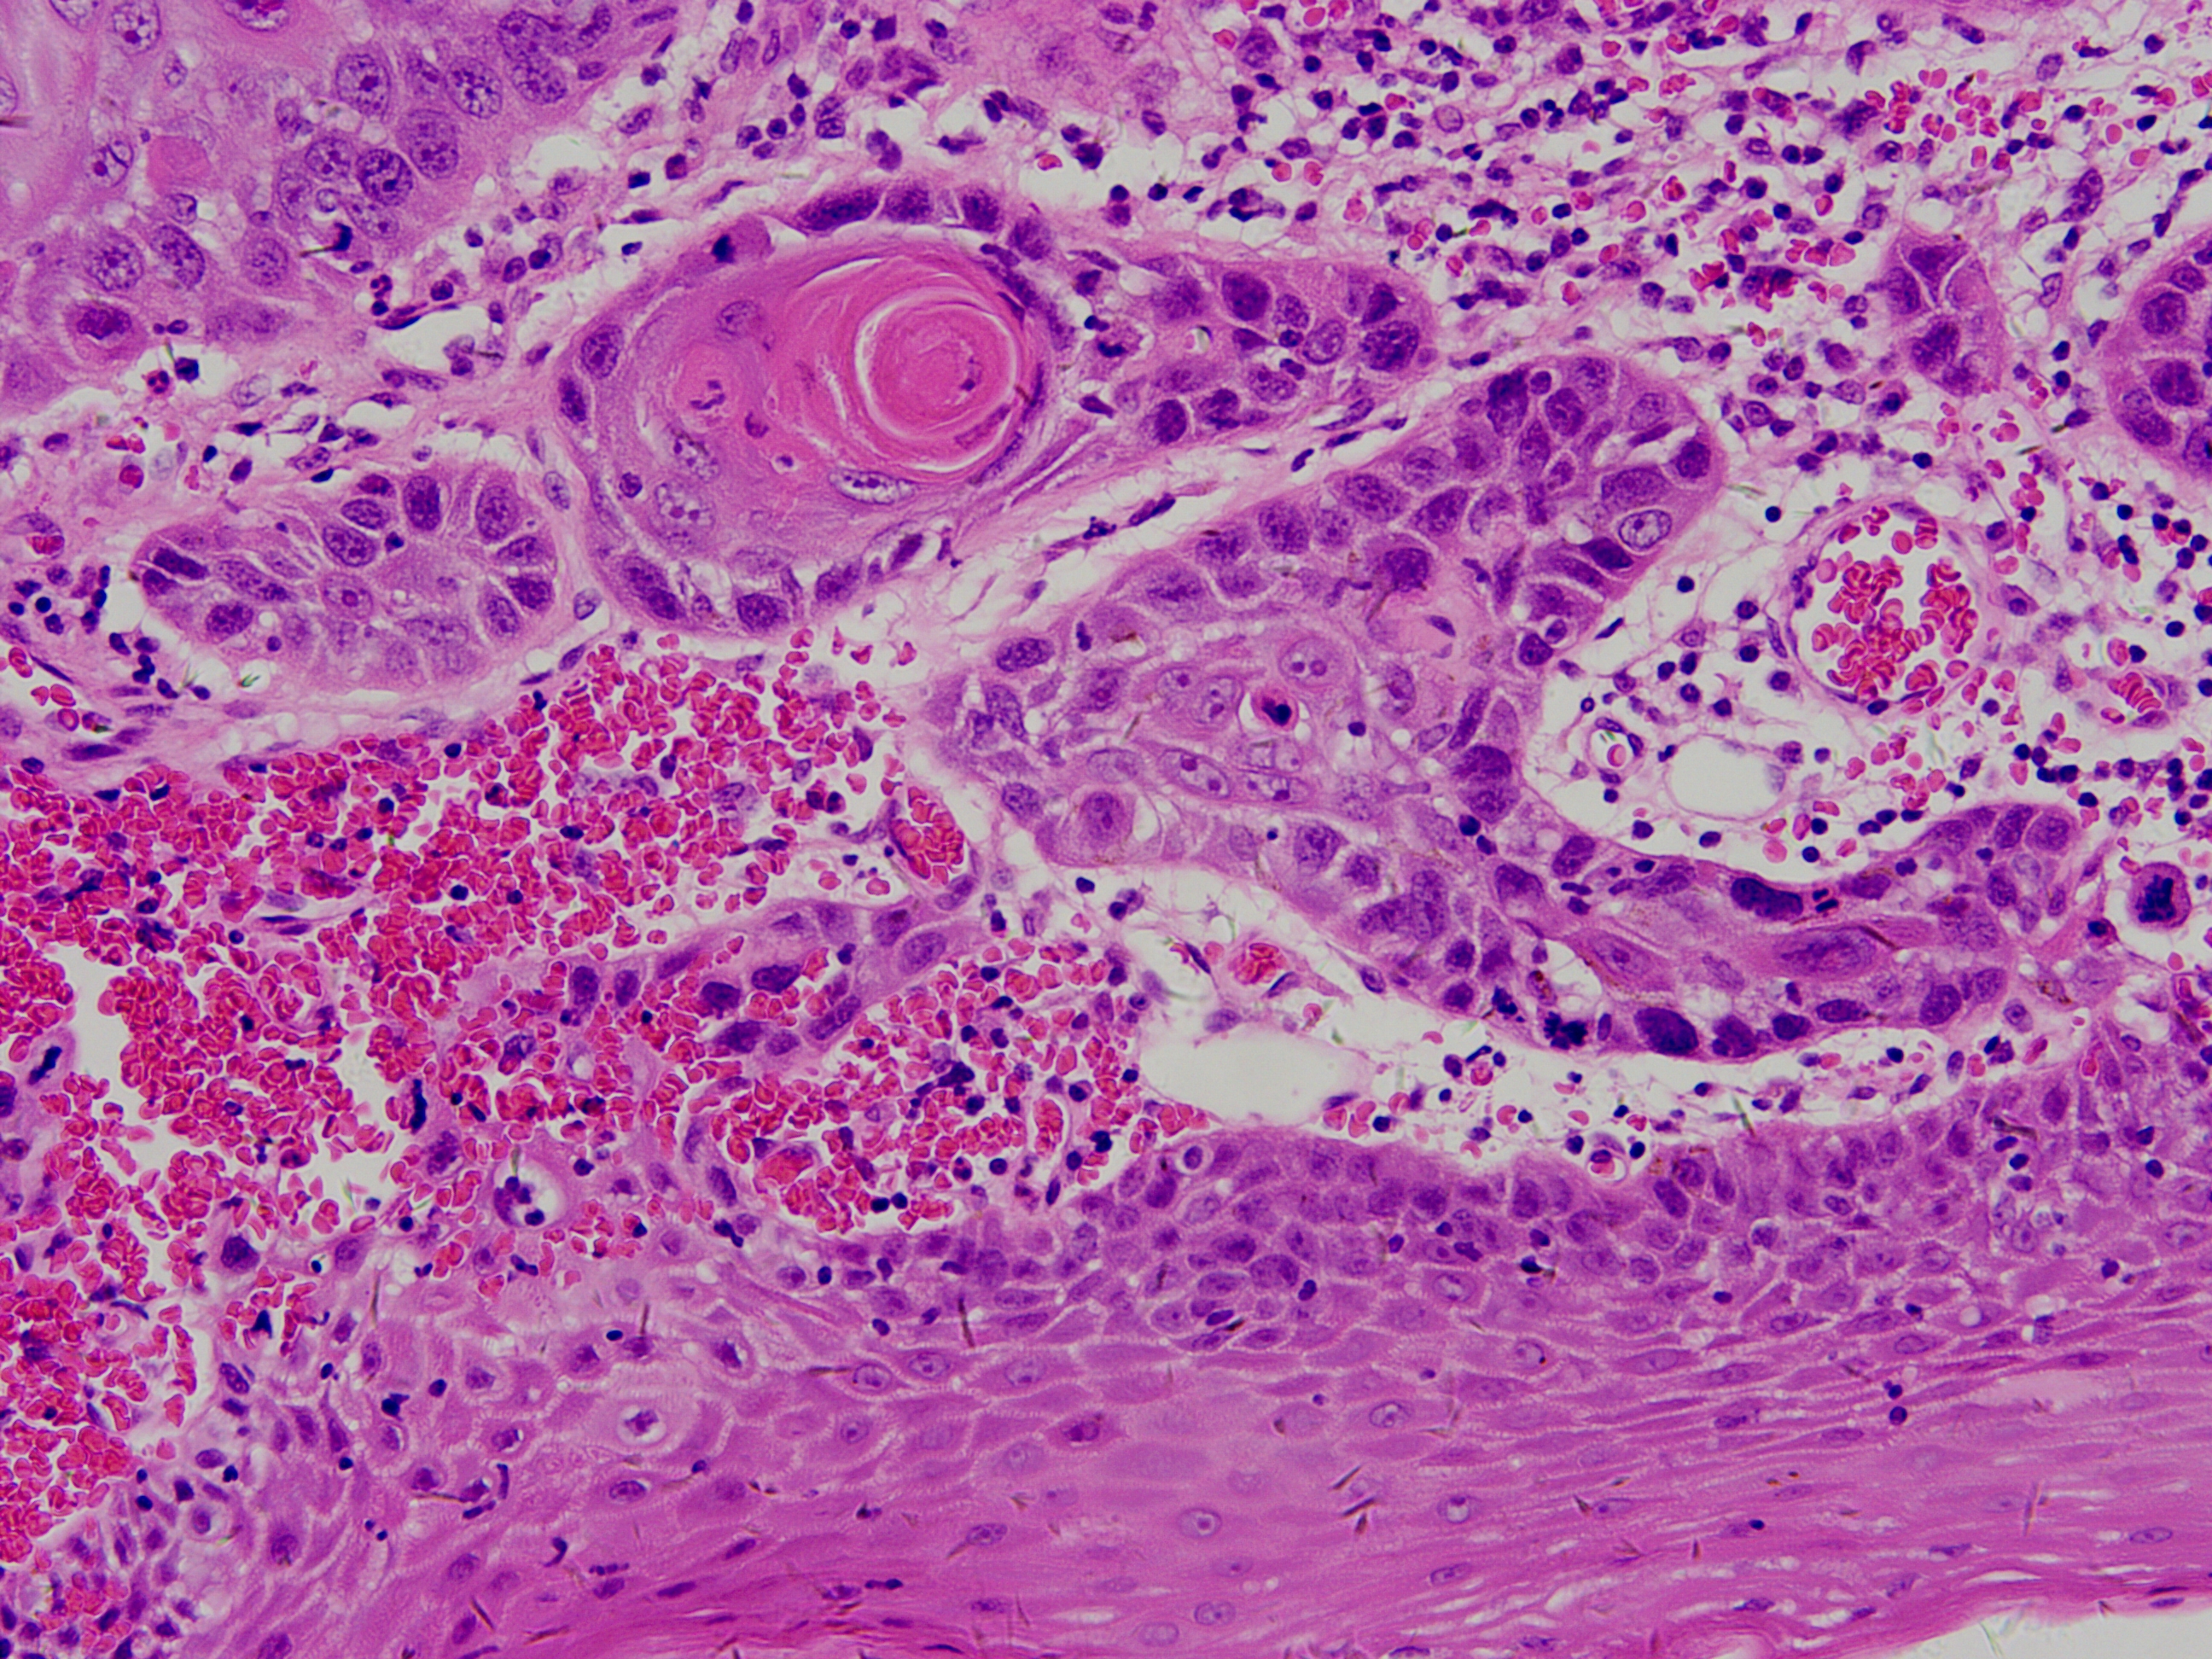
Above: original magnification ×200.
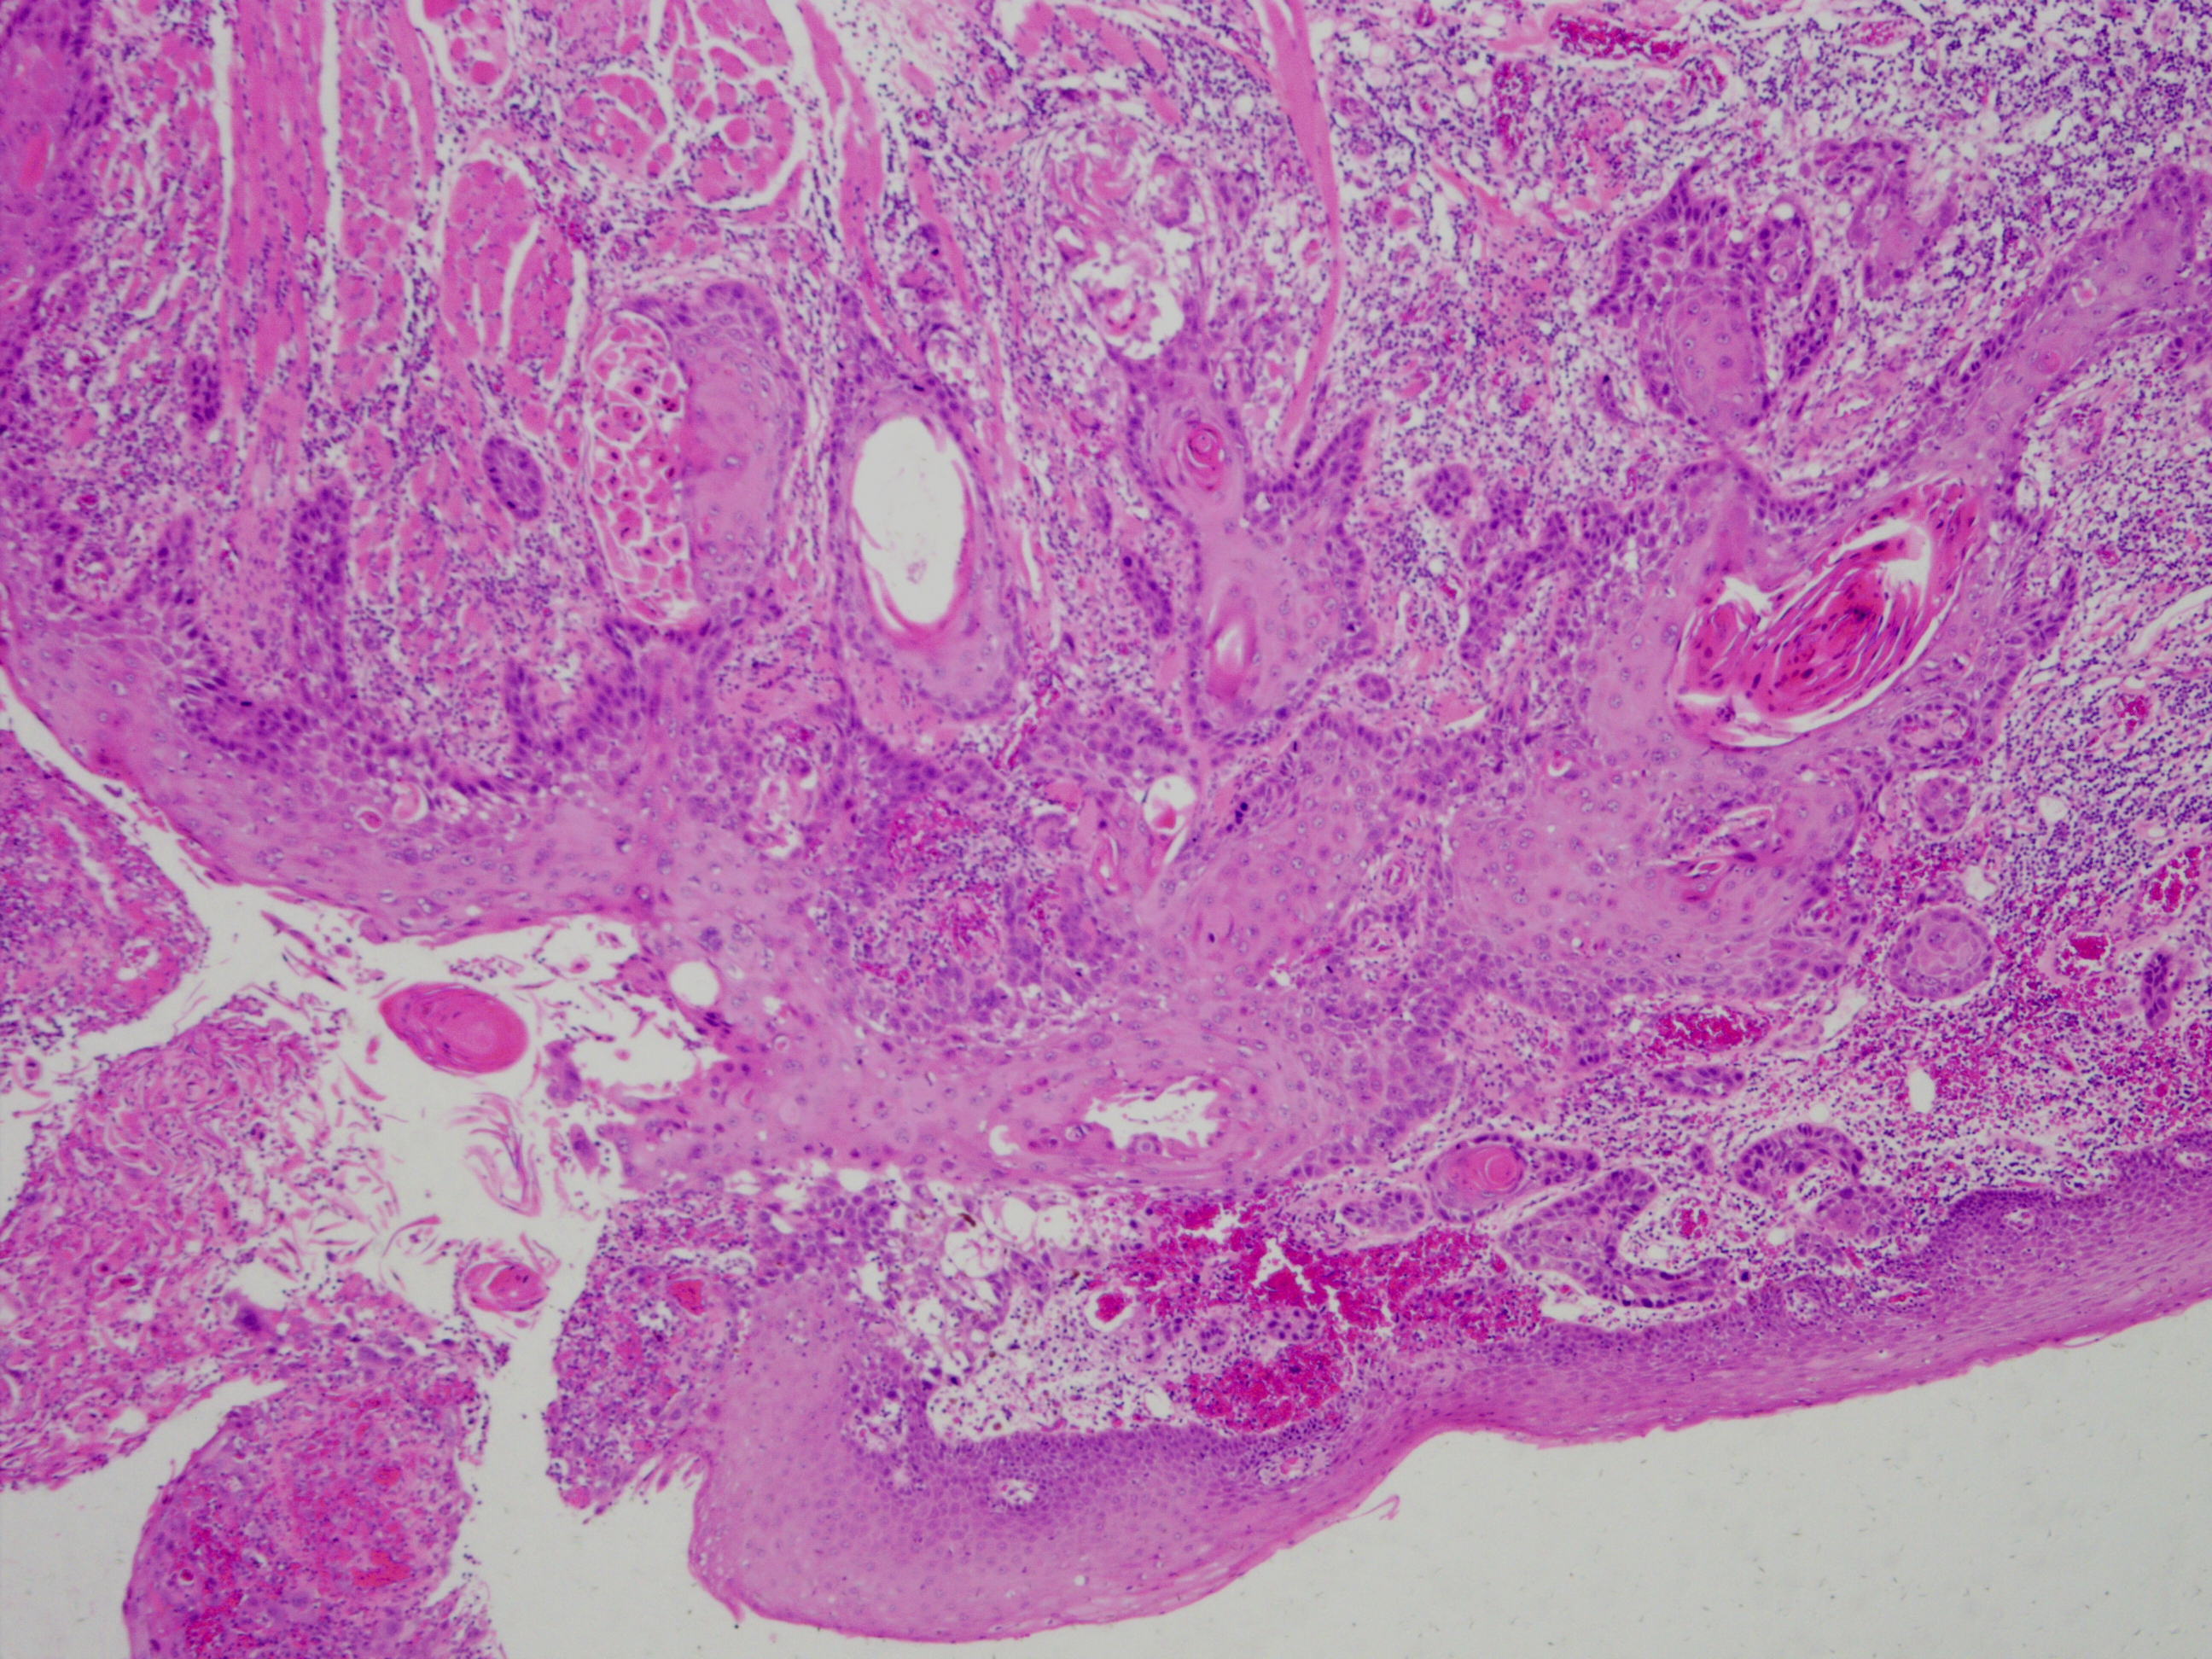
Above: original magnification ×40.
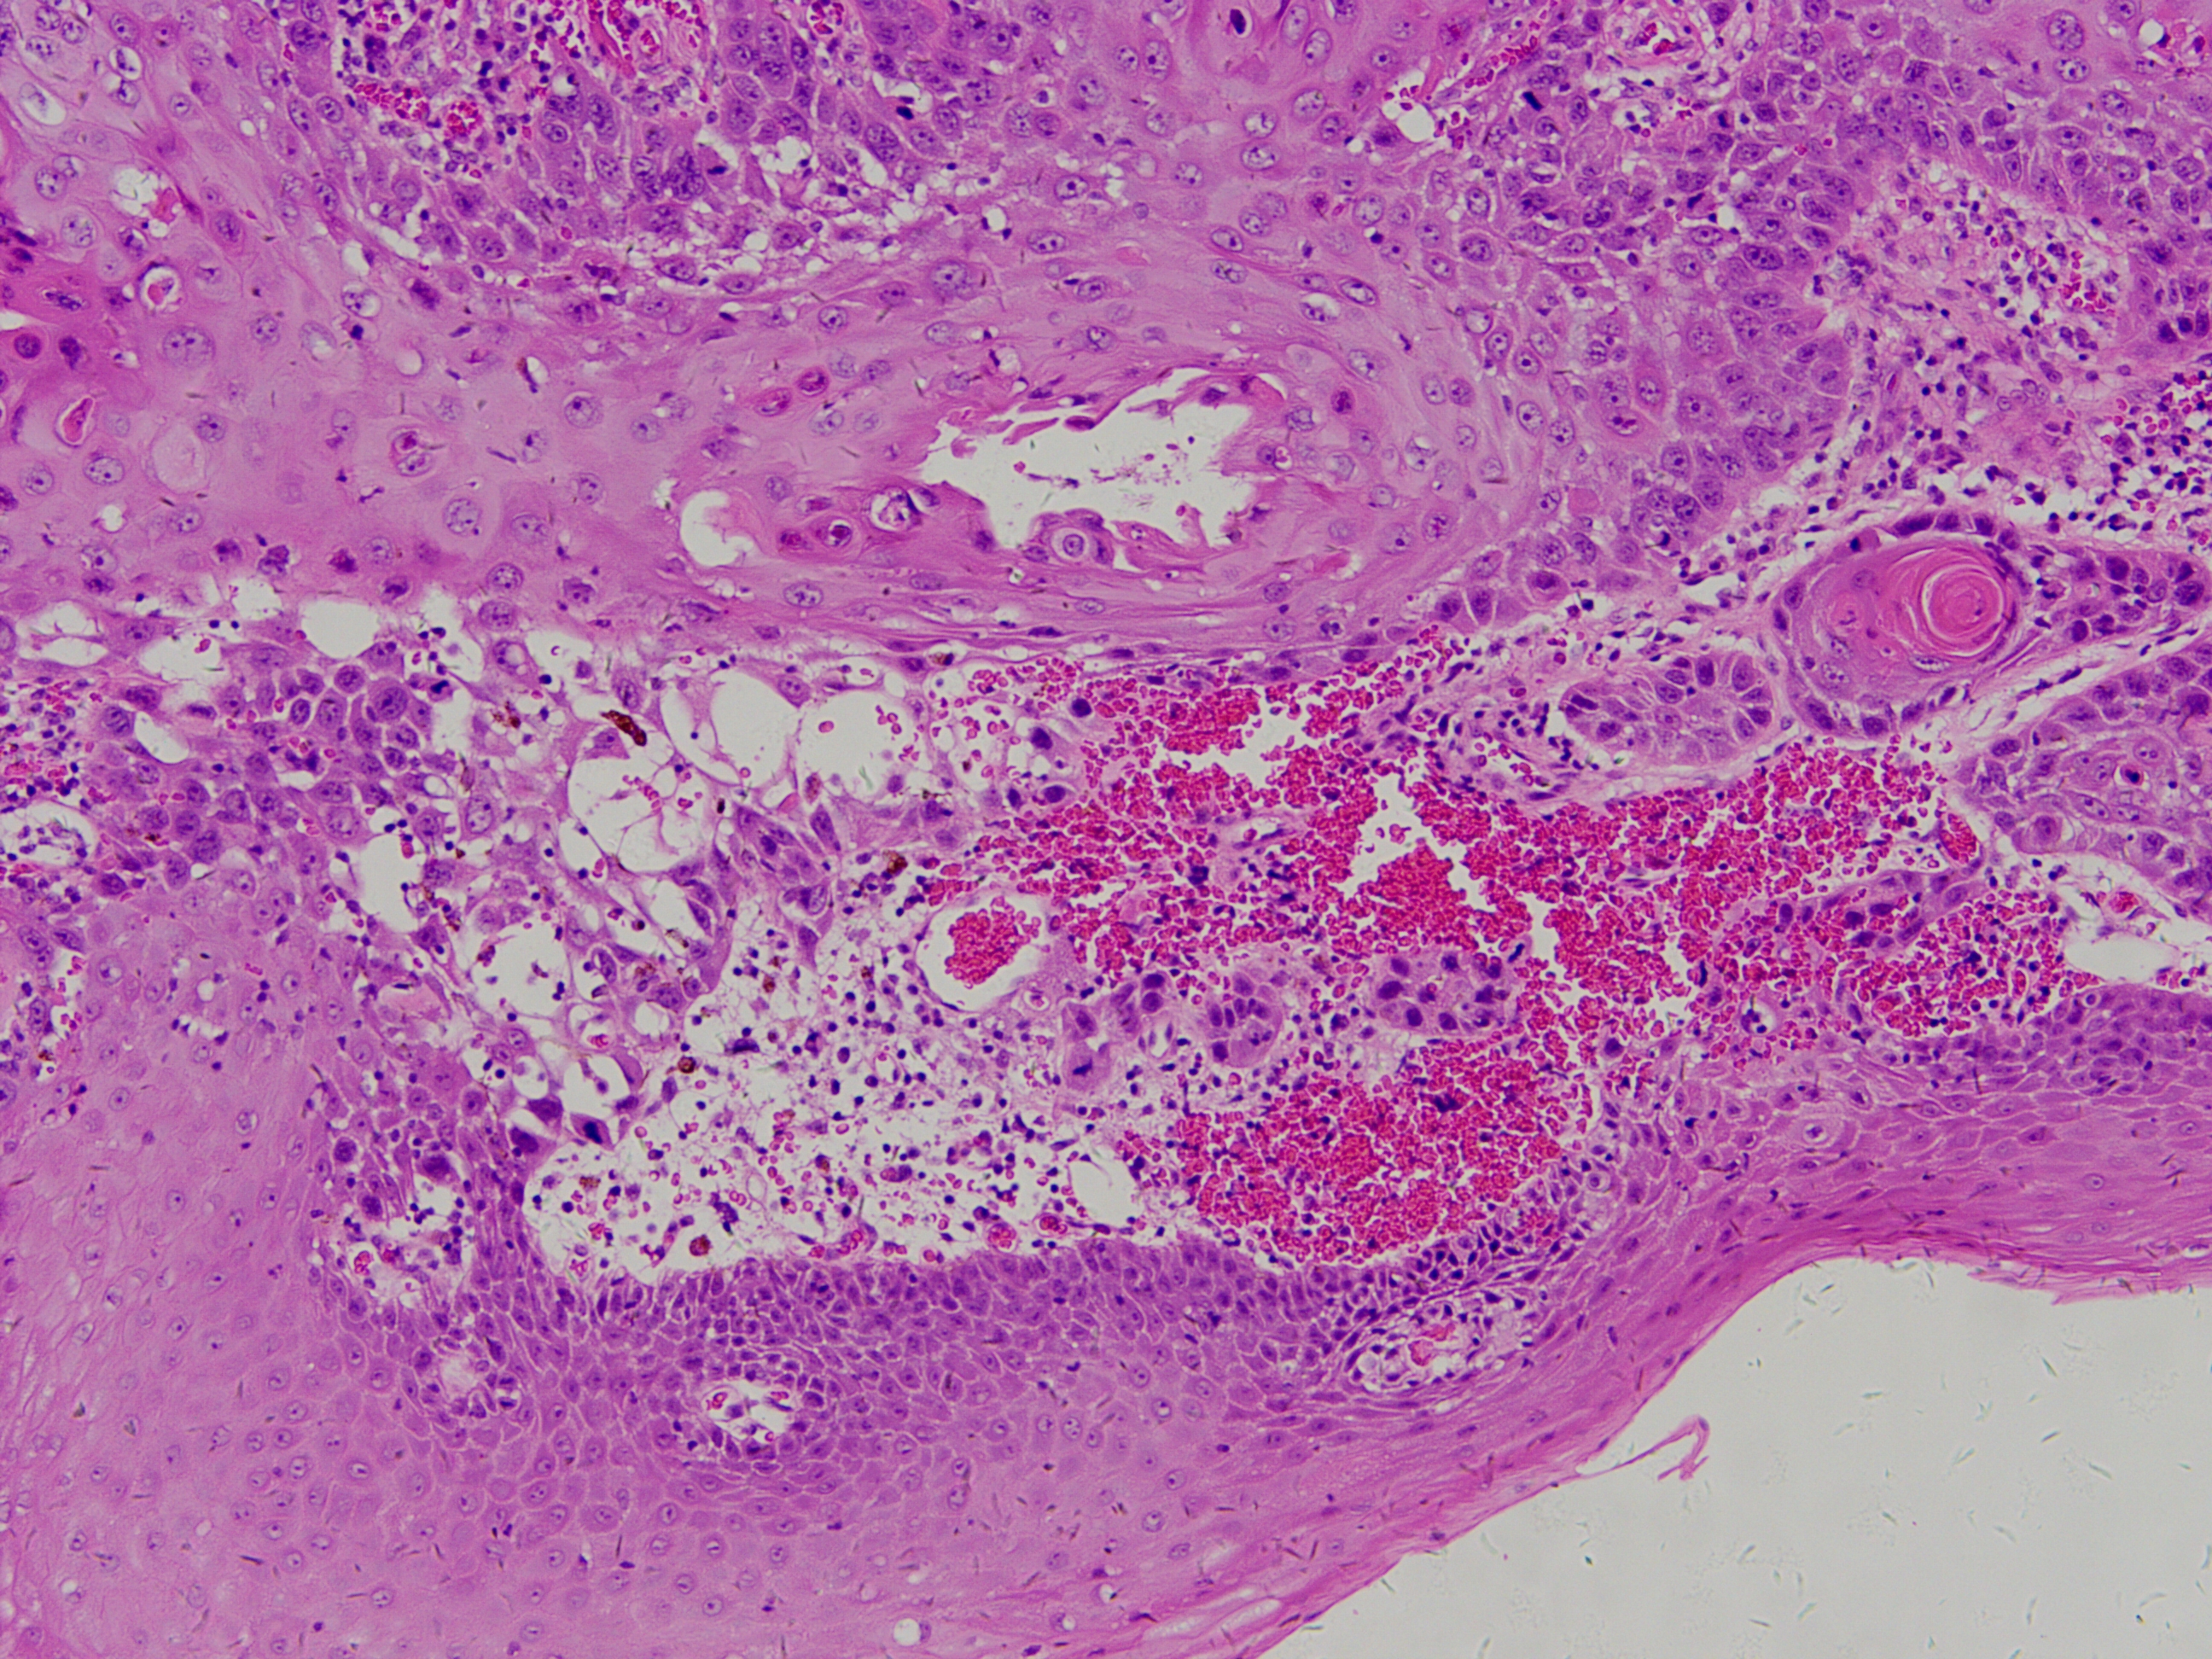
Above: original magnification ×100.
Light microscopy, hematoxylin and eosin stain, tissue from the tongue. In view is the tumor.
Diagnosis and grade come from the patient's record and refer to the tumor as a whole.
Diagnosis: oral squamous cell carcinoma
Tumor differentiation: moderately differentiated